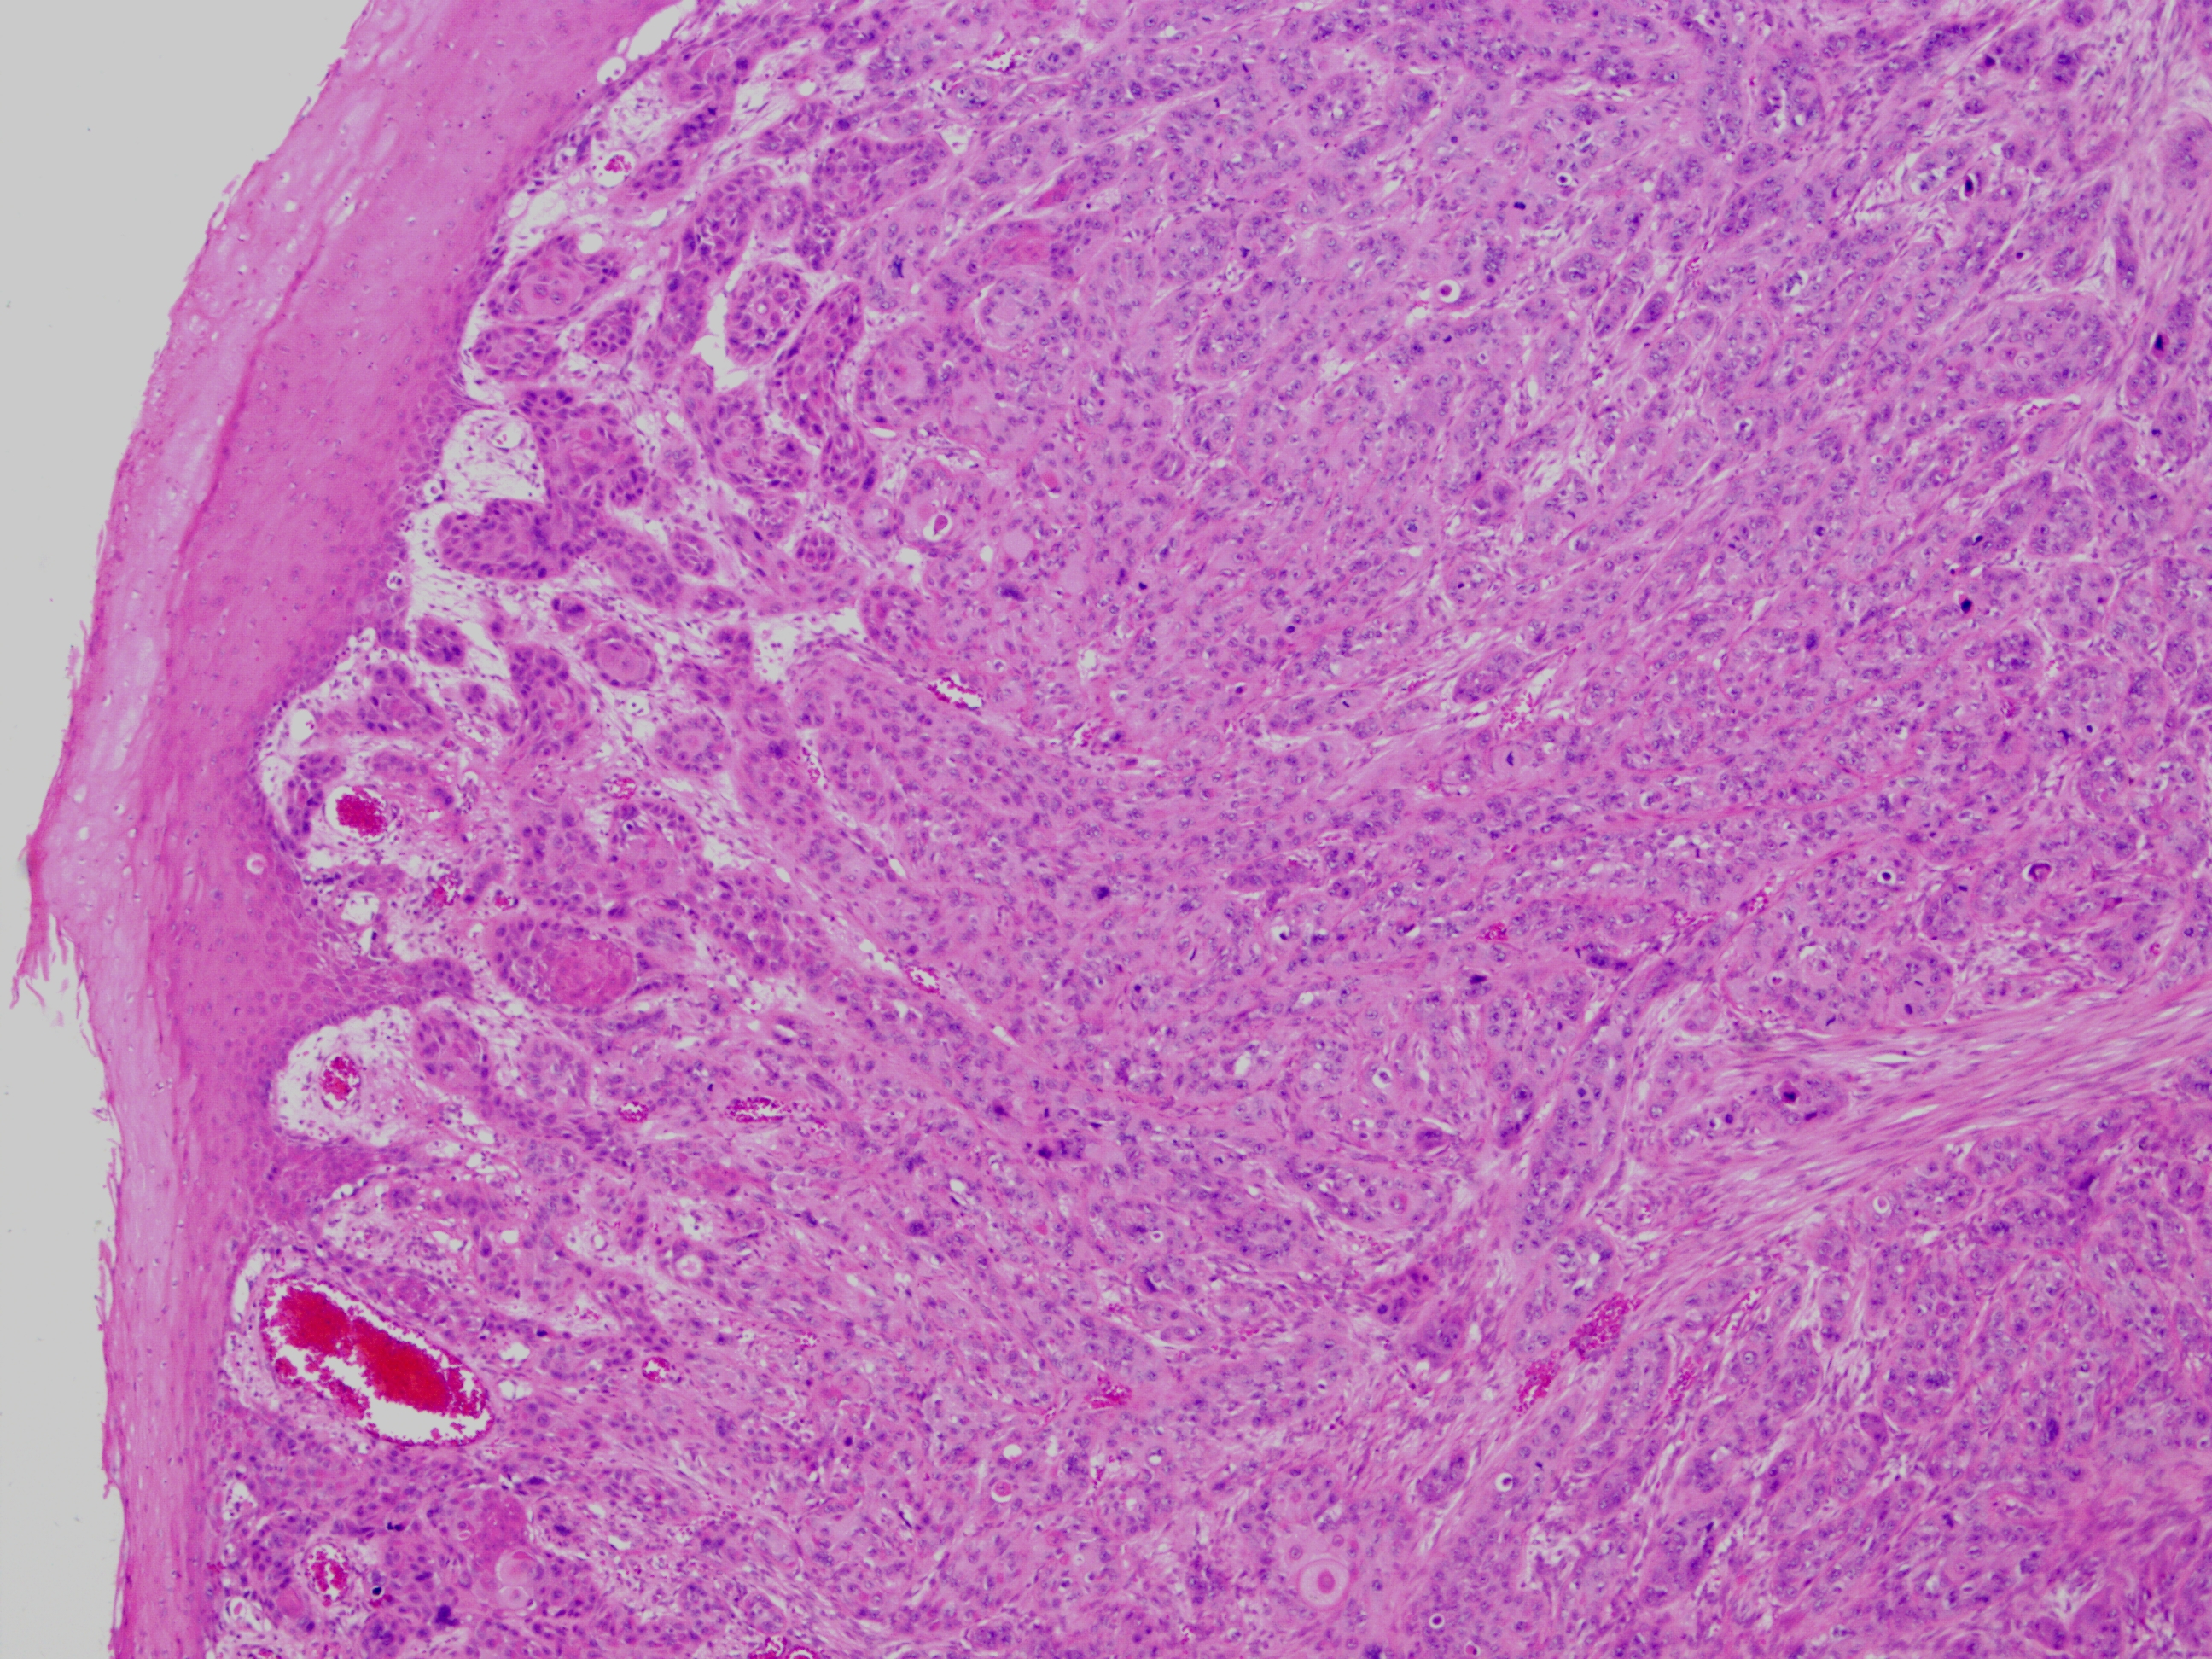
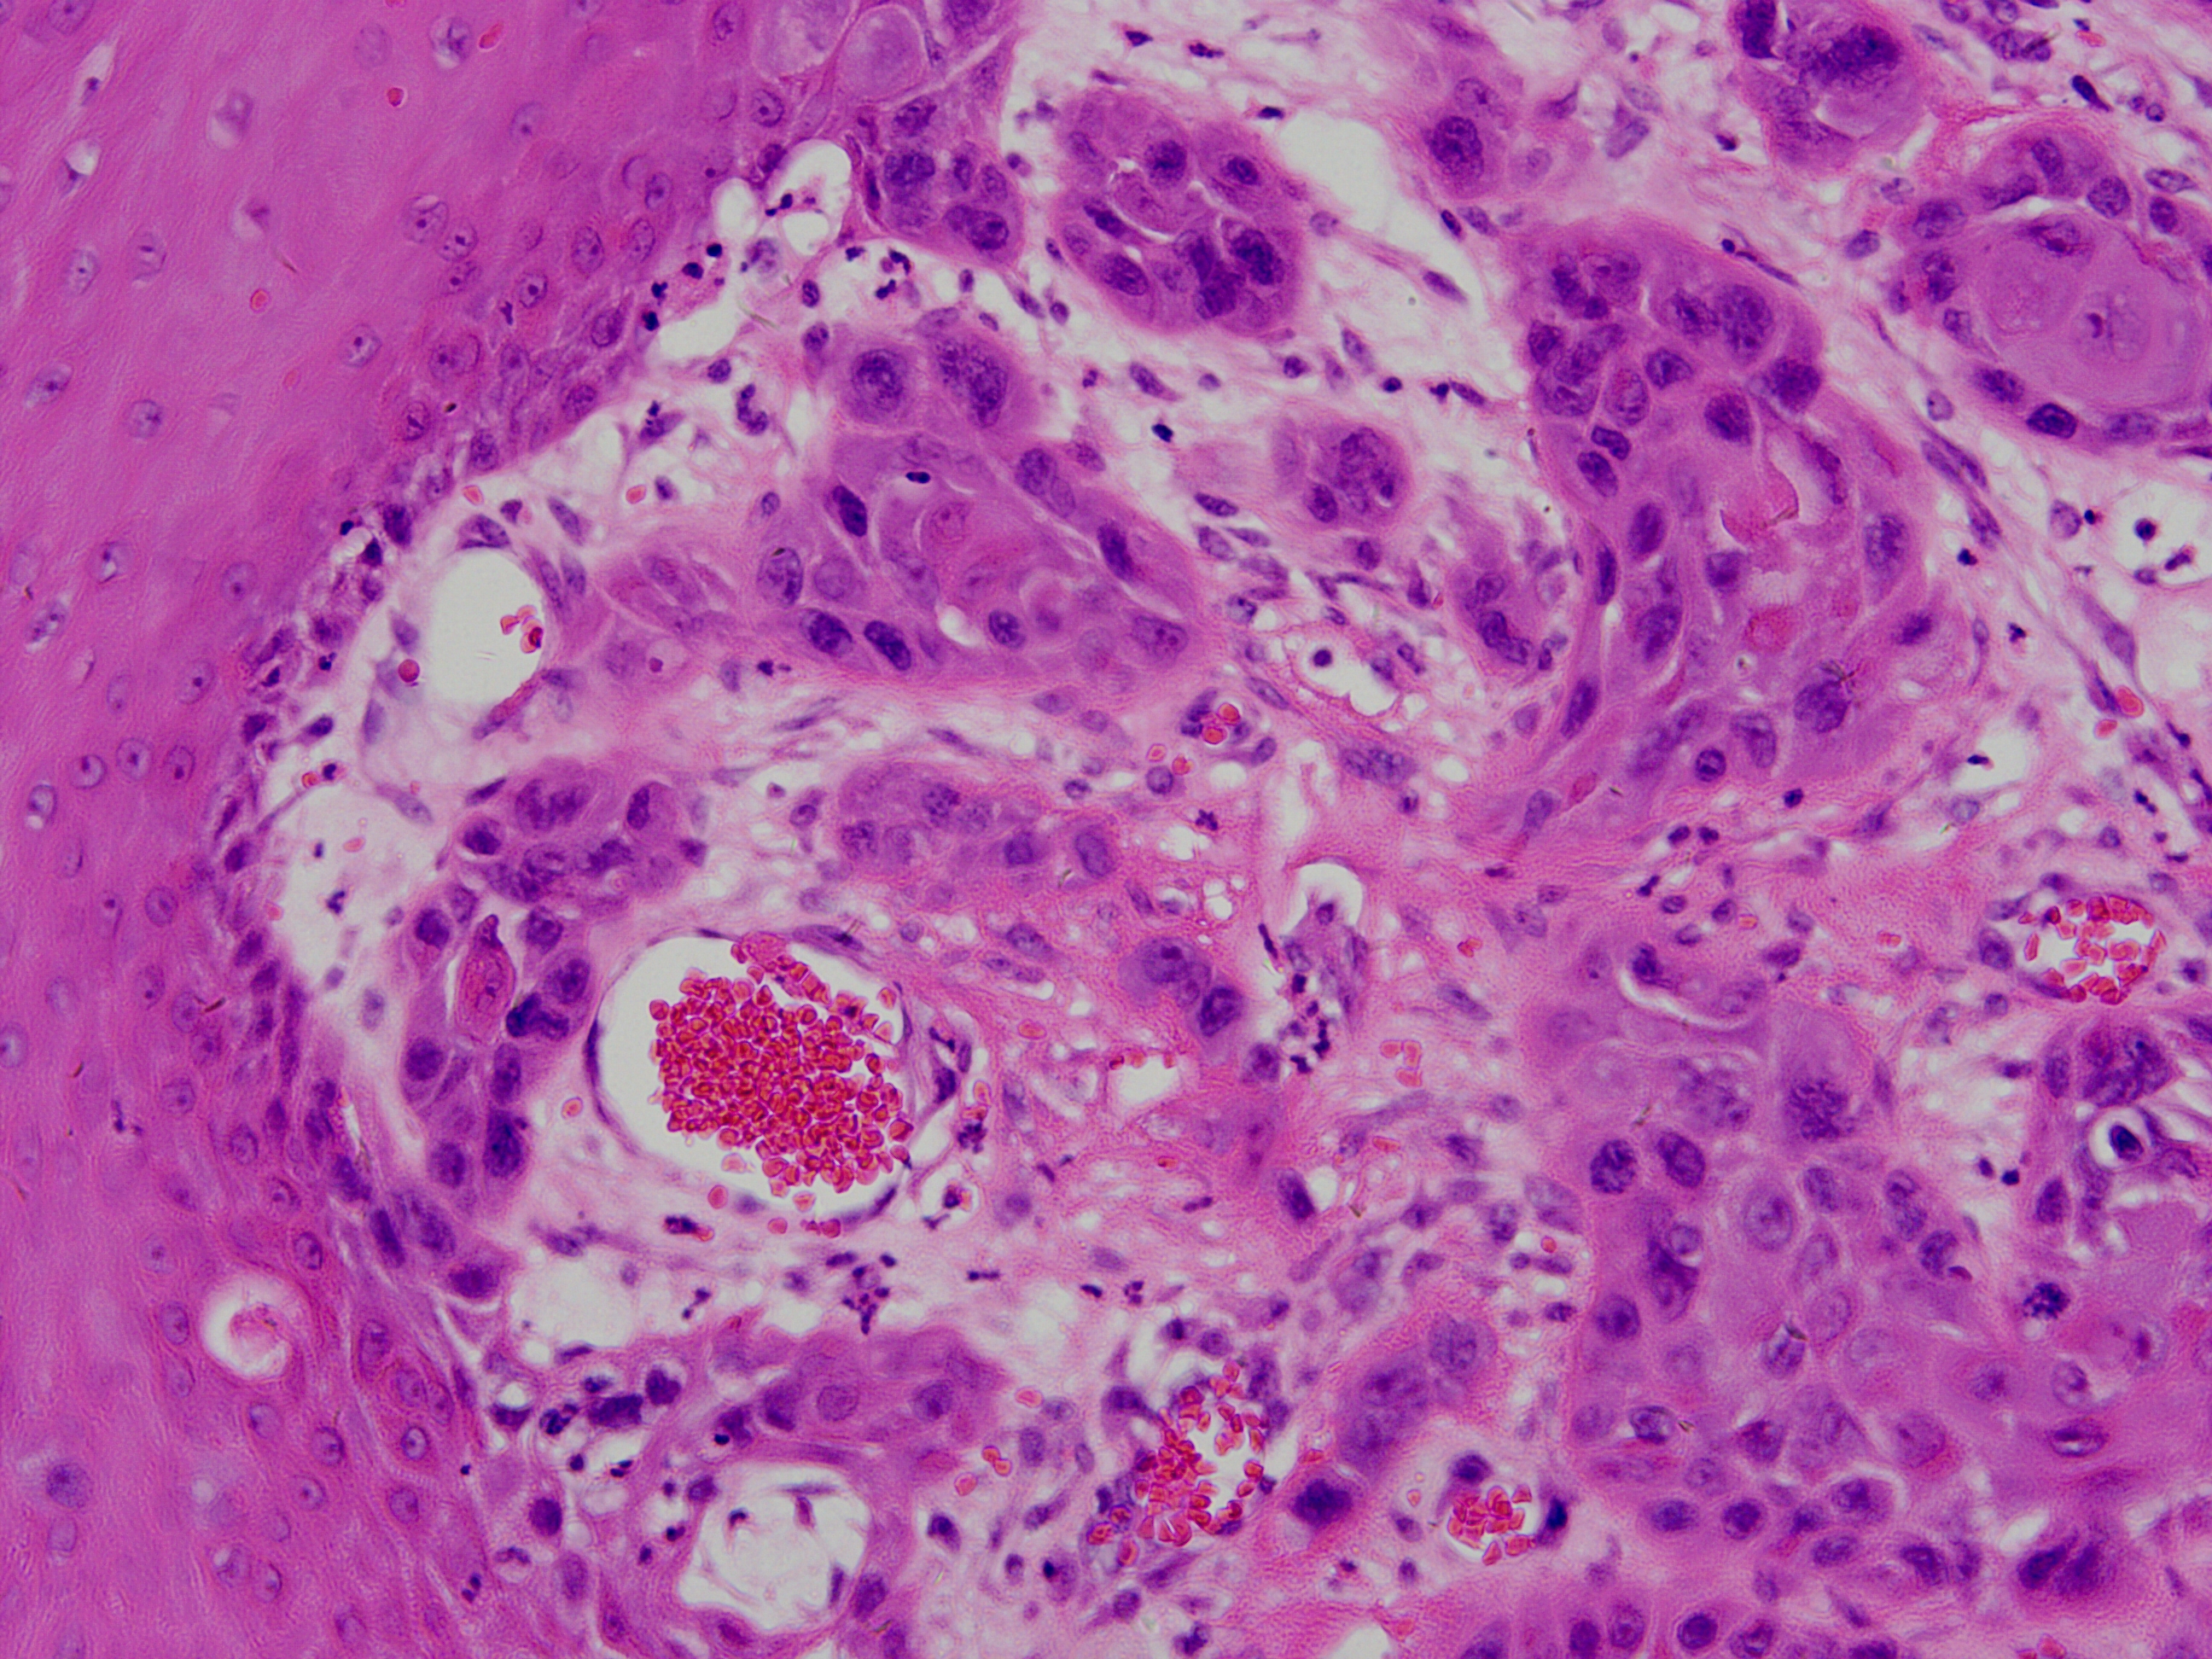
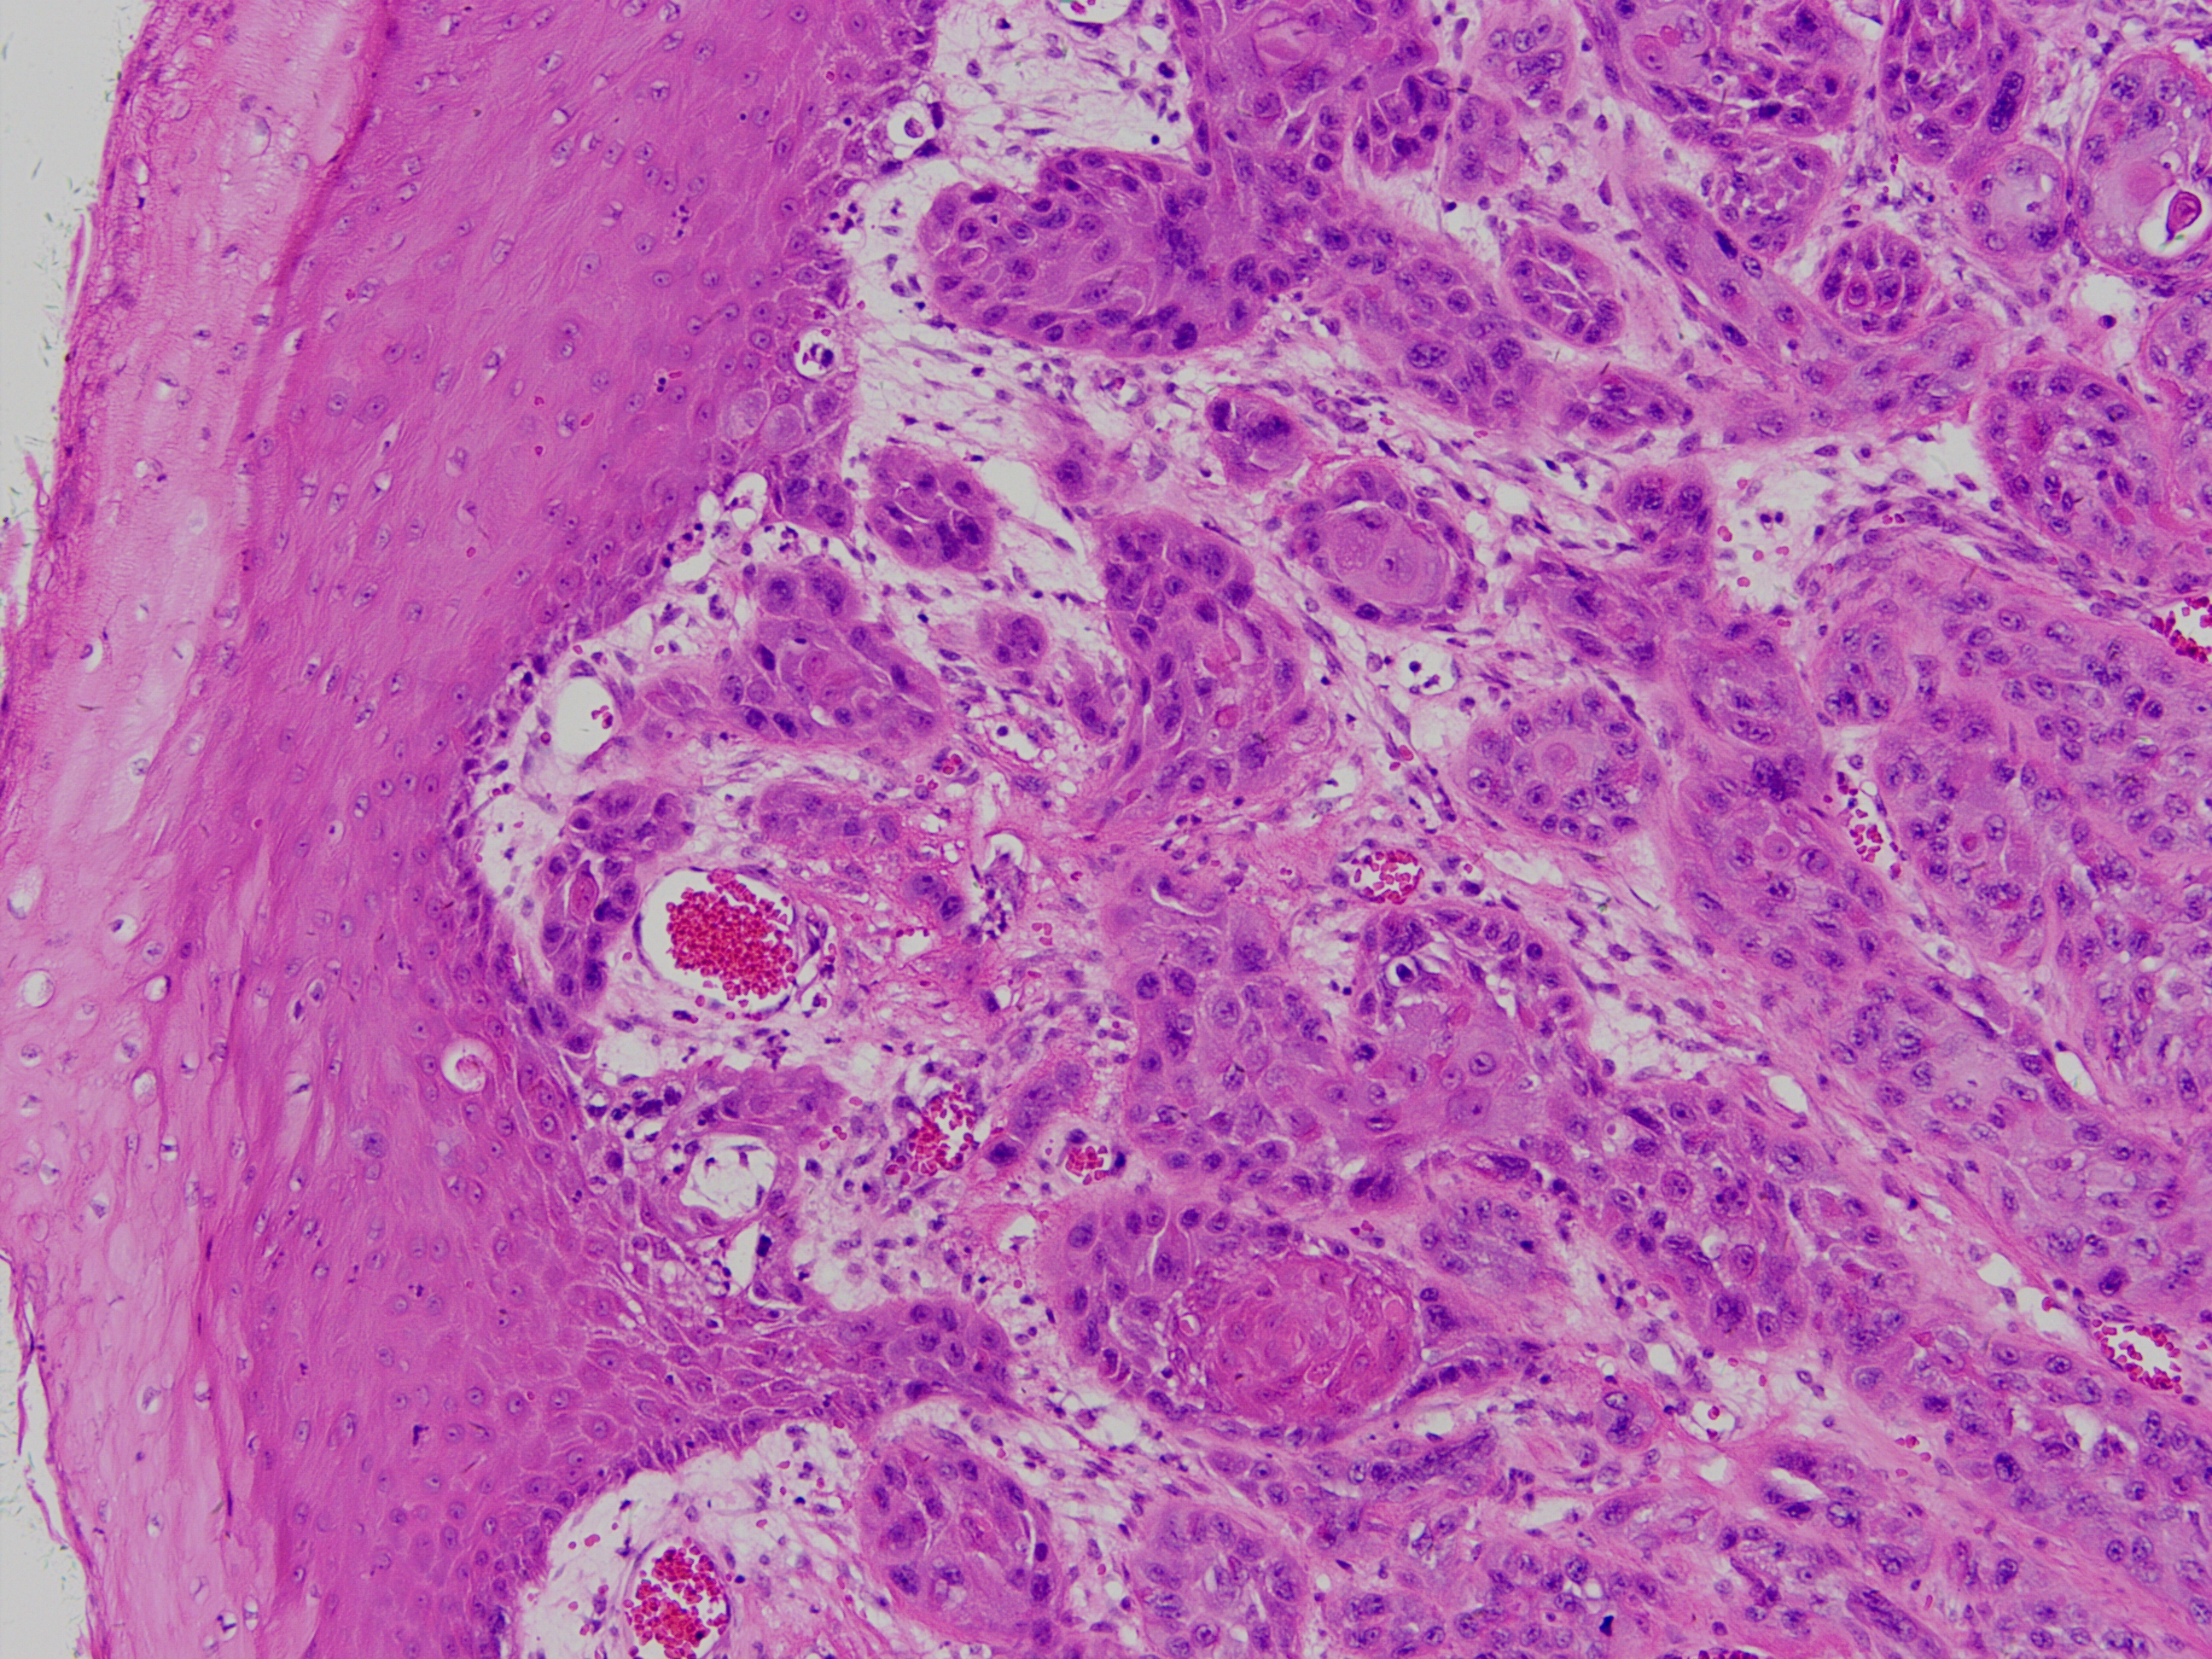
Paraffin section from the tongue, H&E: three microscope photos from the tumor at ×40, ×200 and ×100, in that order.
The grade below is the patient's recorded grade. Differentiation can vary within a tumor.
Diagnosis: squamous cell carcinoma
Histologic grade: moderately differentiated